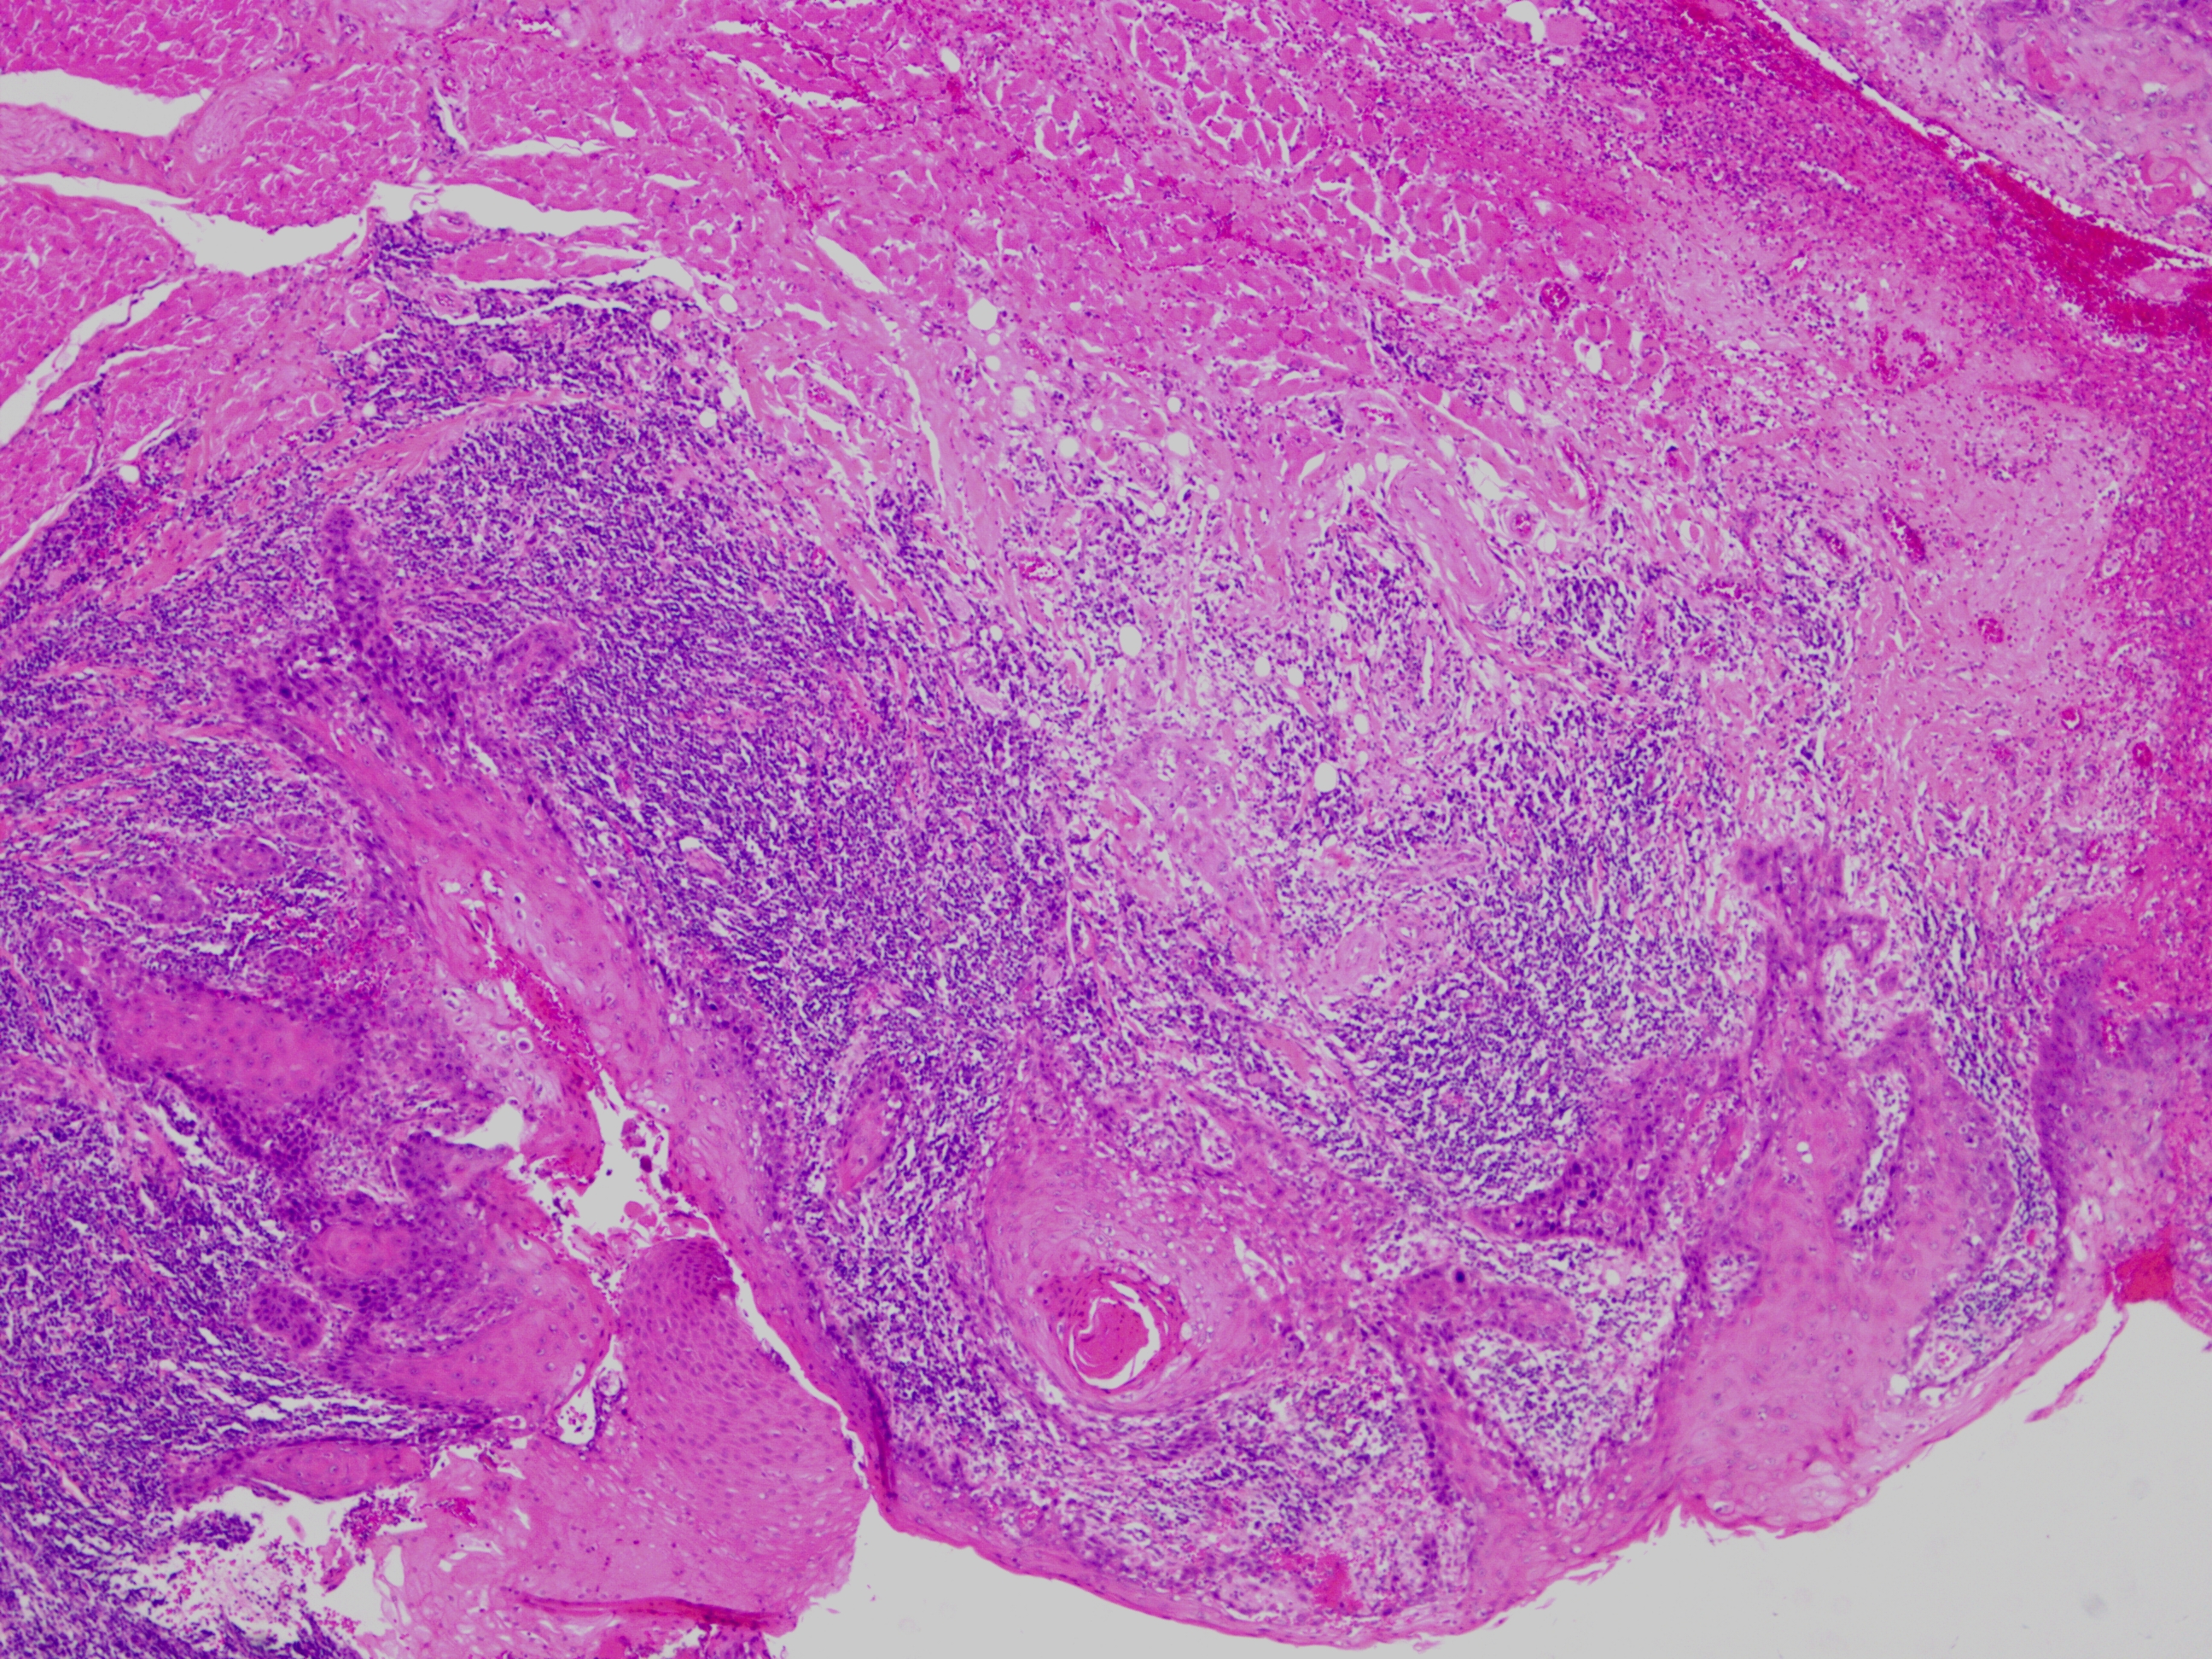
Image 1: H&E stain, ×40.
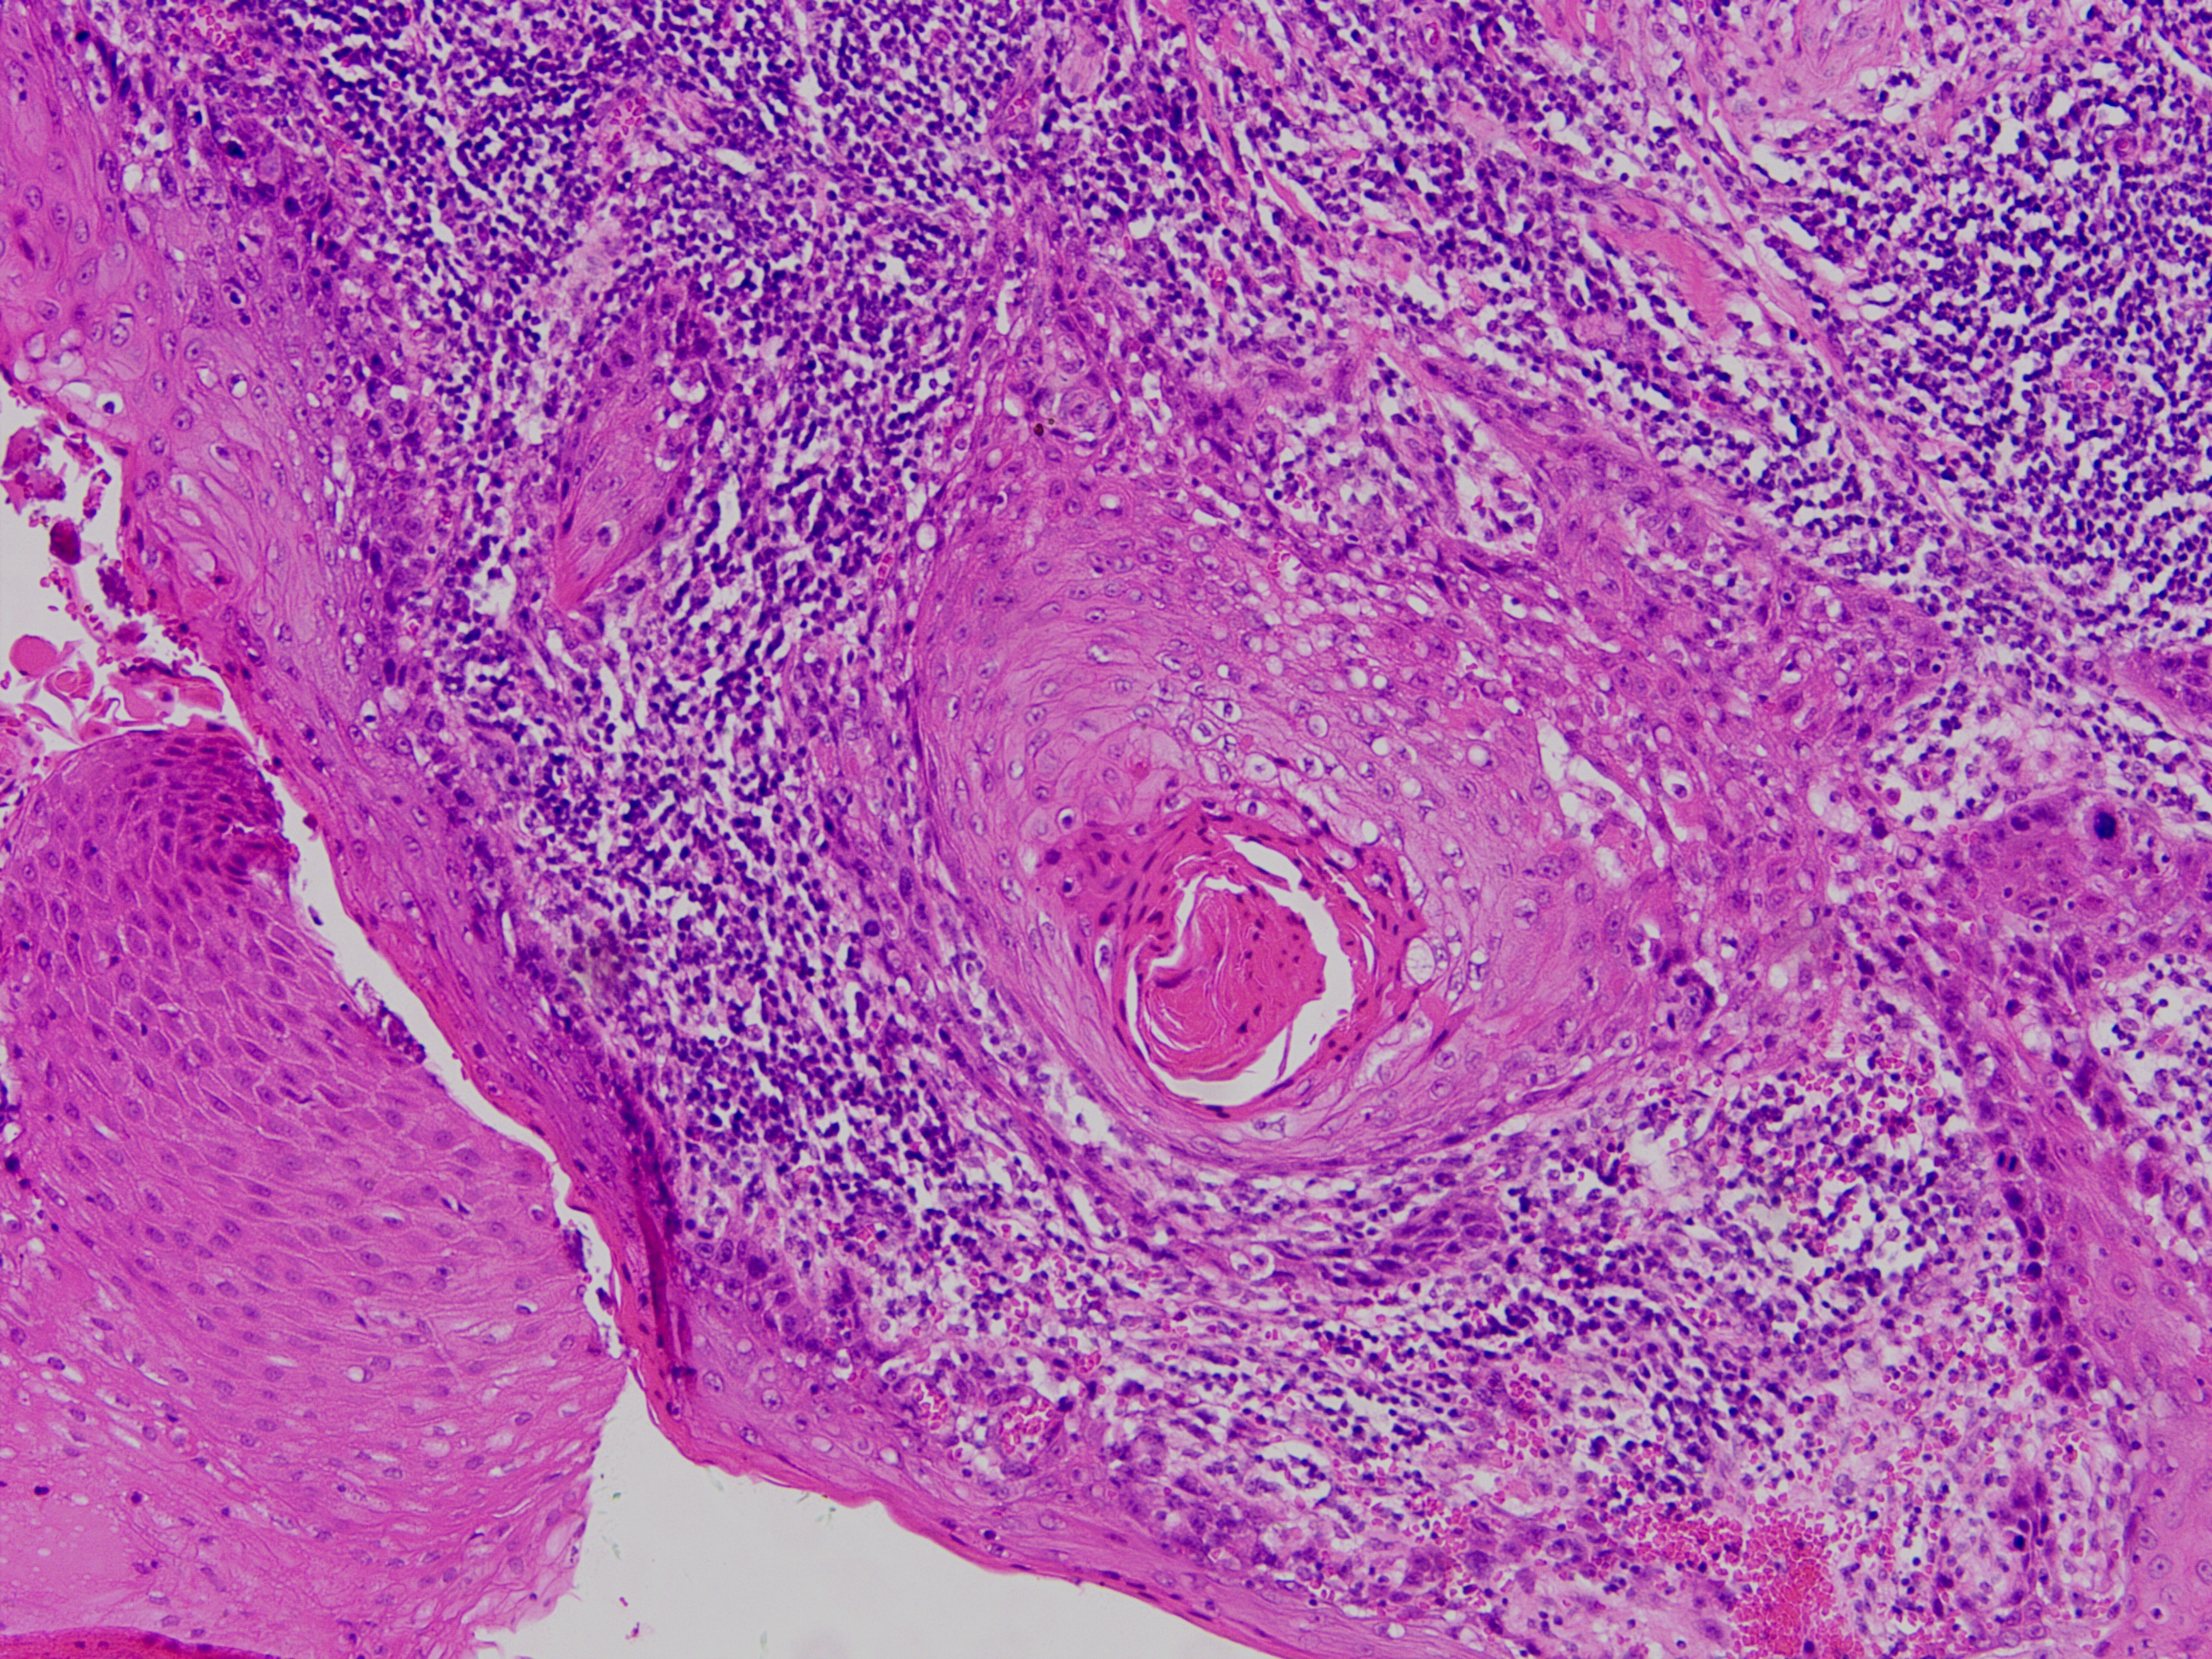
Image 2: H&E stain, ×100.
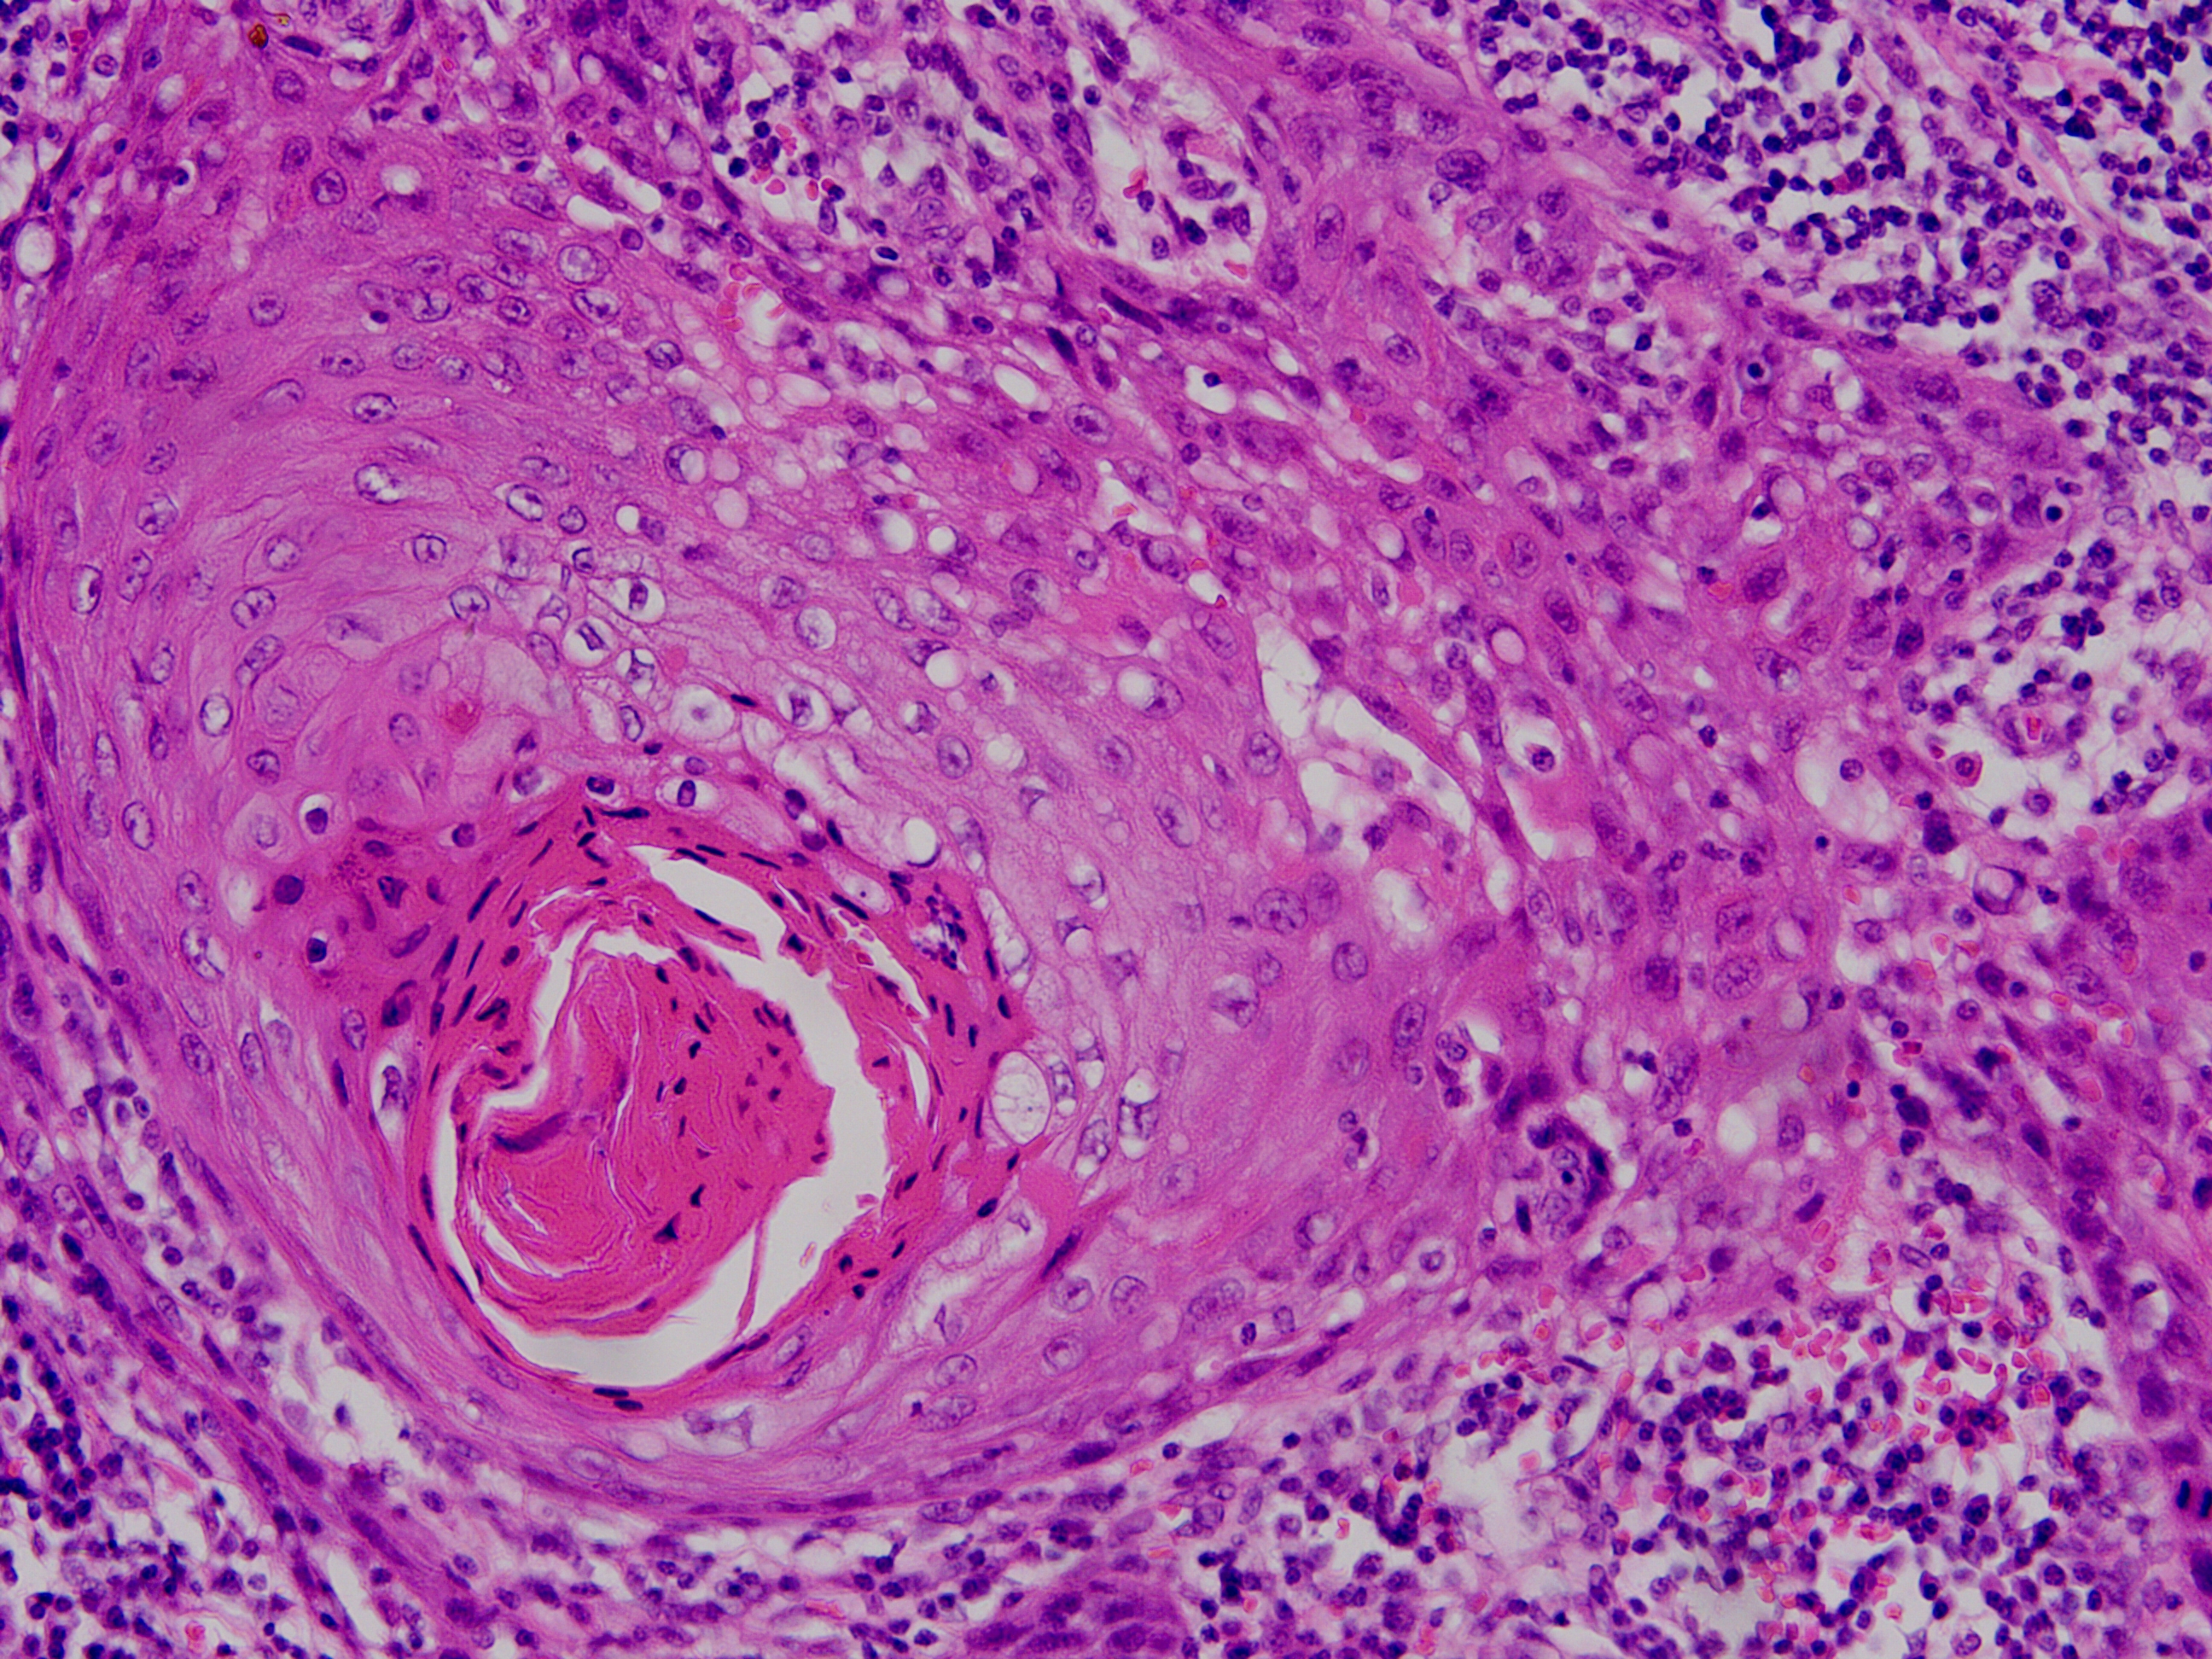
Image 3: H&E stain, ×200.
H&E section from the gingiva or jaw showing the tumor.
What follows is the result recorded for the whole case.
The diagnosis is moderately differentiated squamous cell carcinoma of the gingiva or jaw.